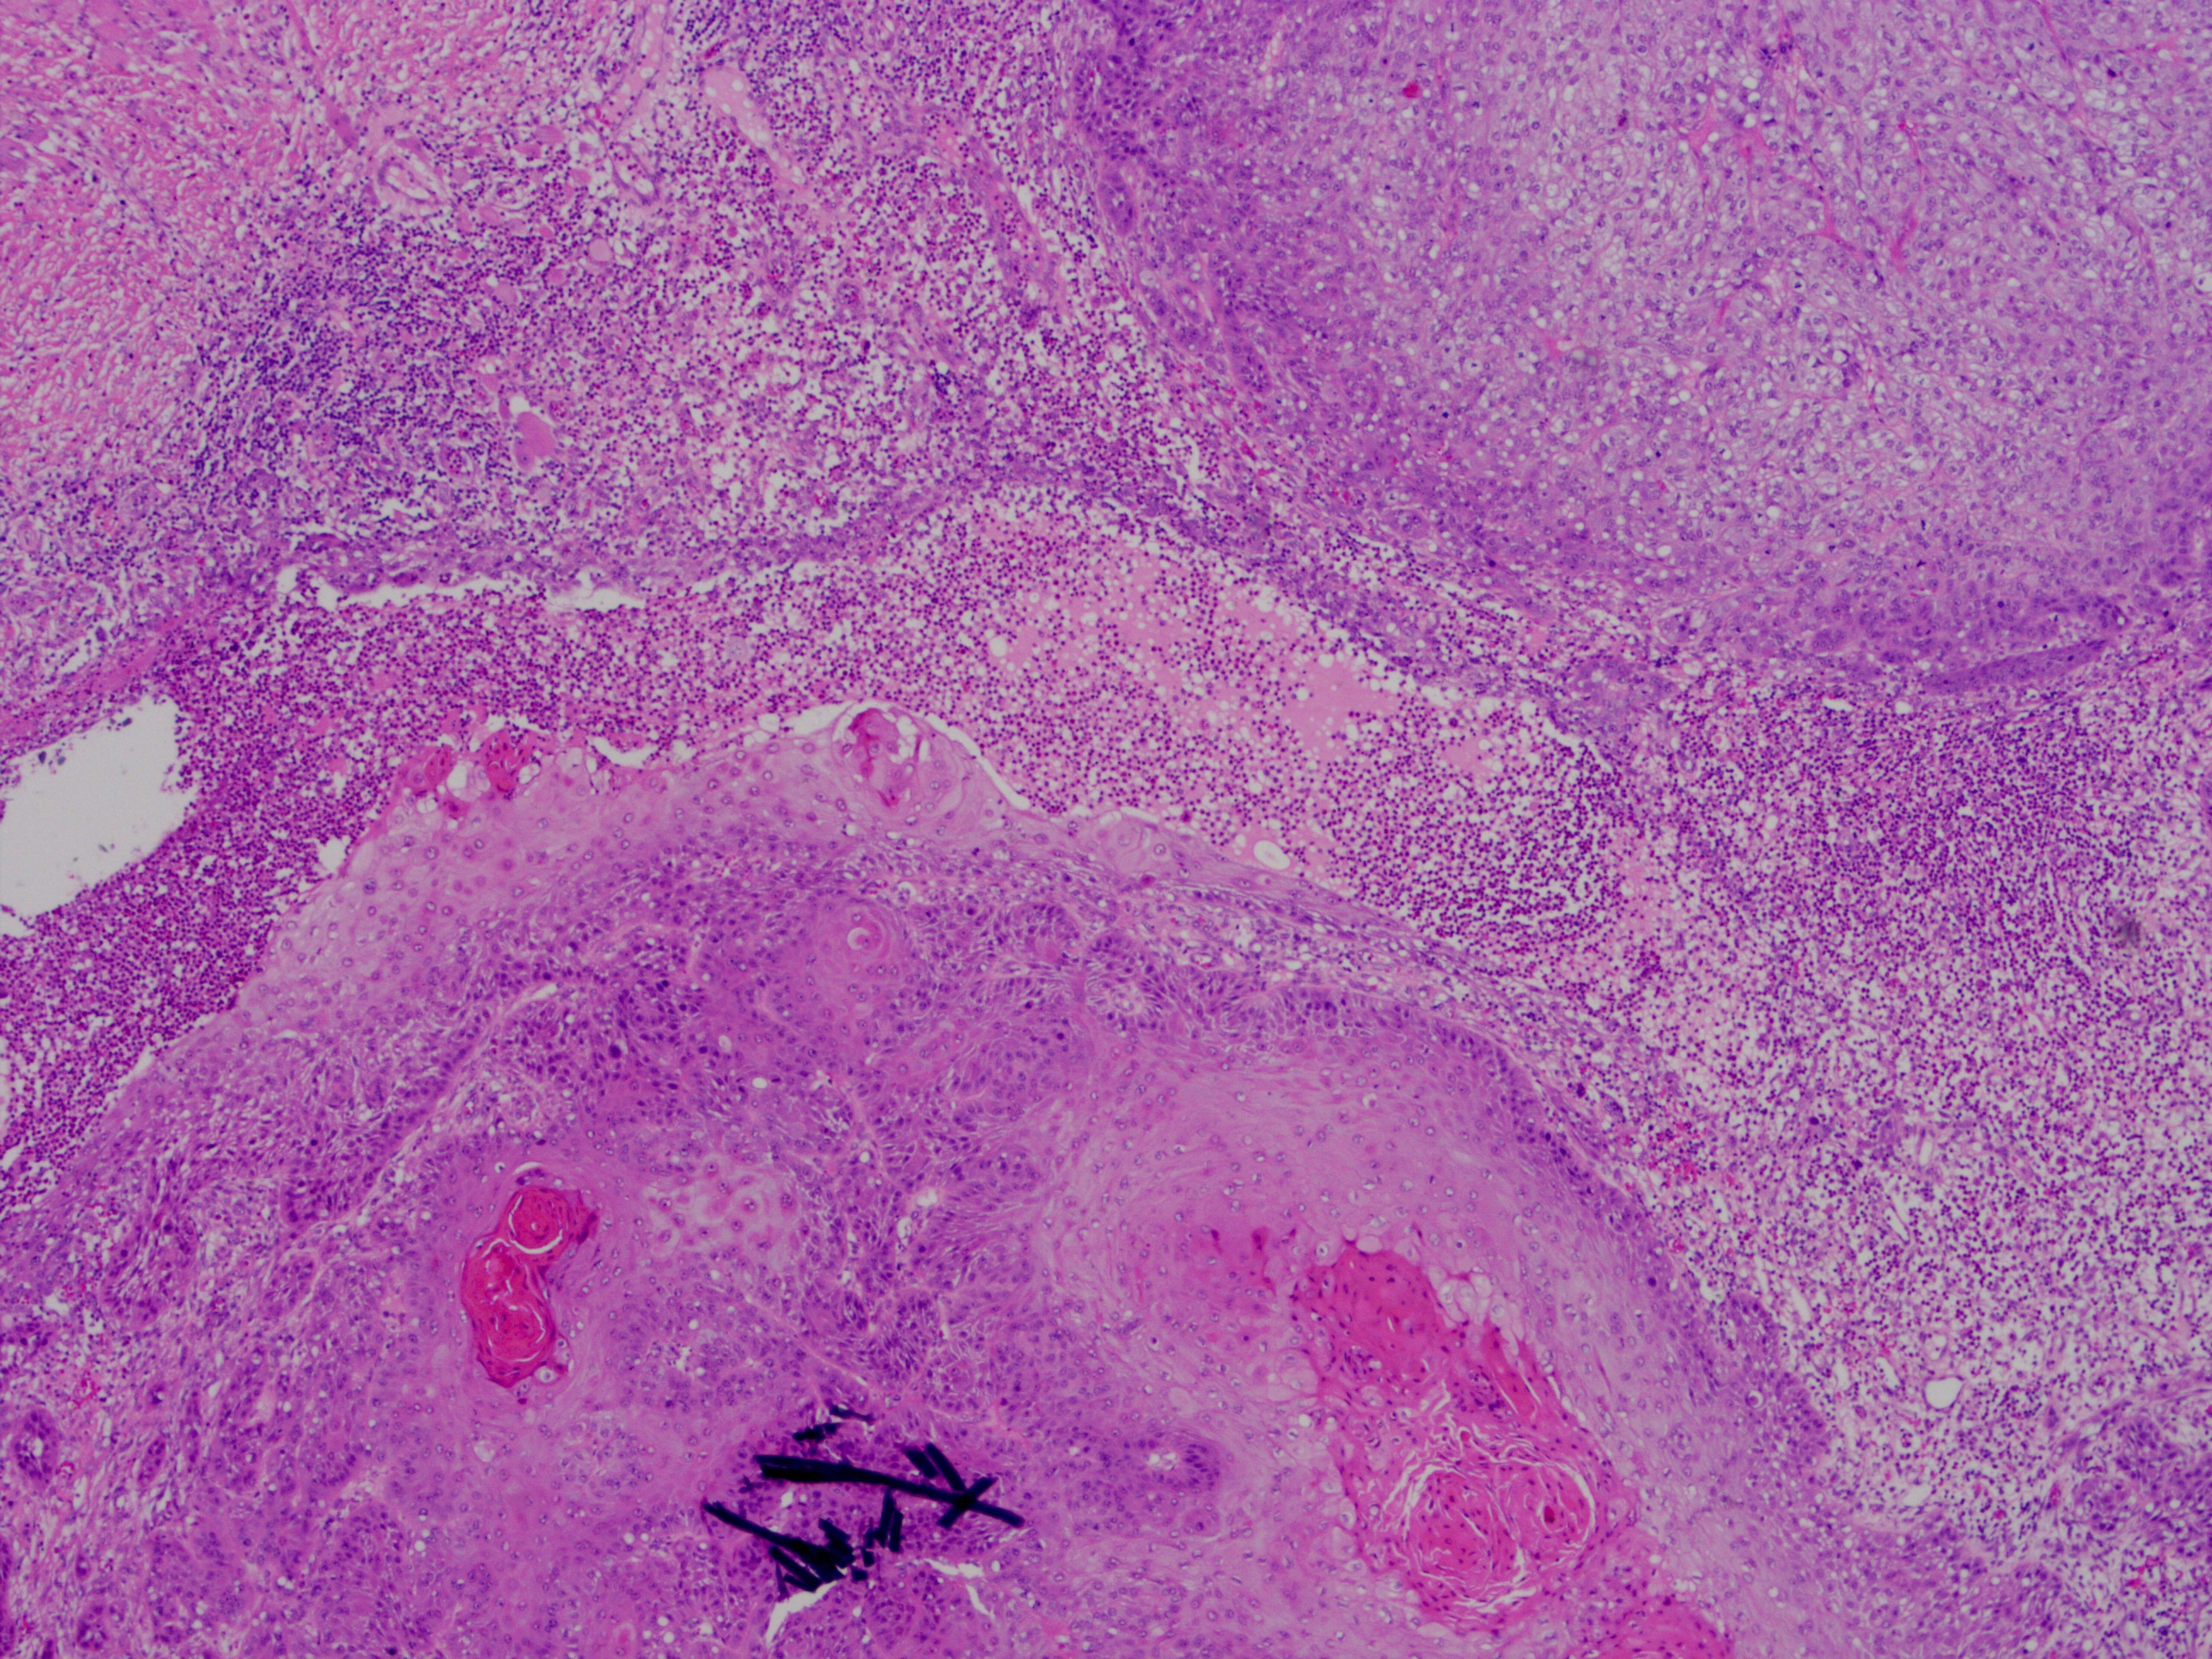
Above: 4× objective.
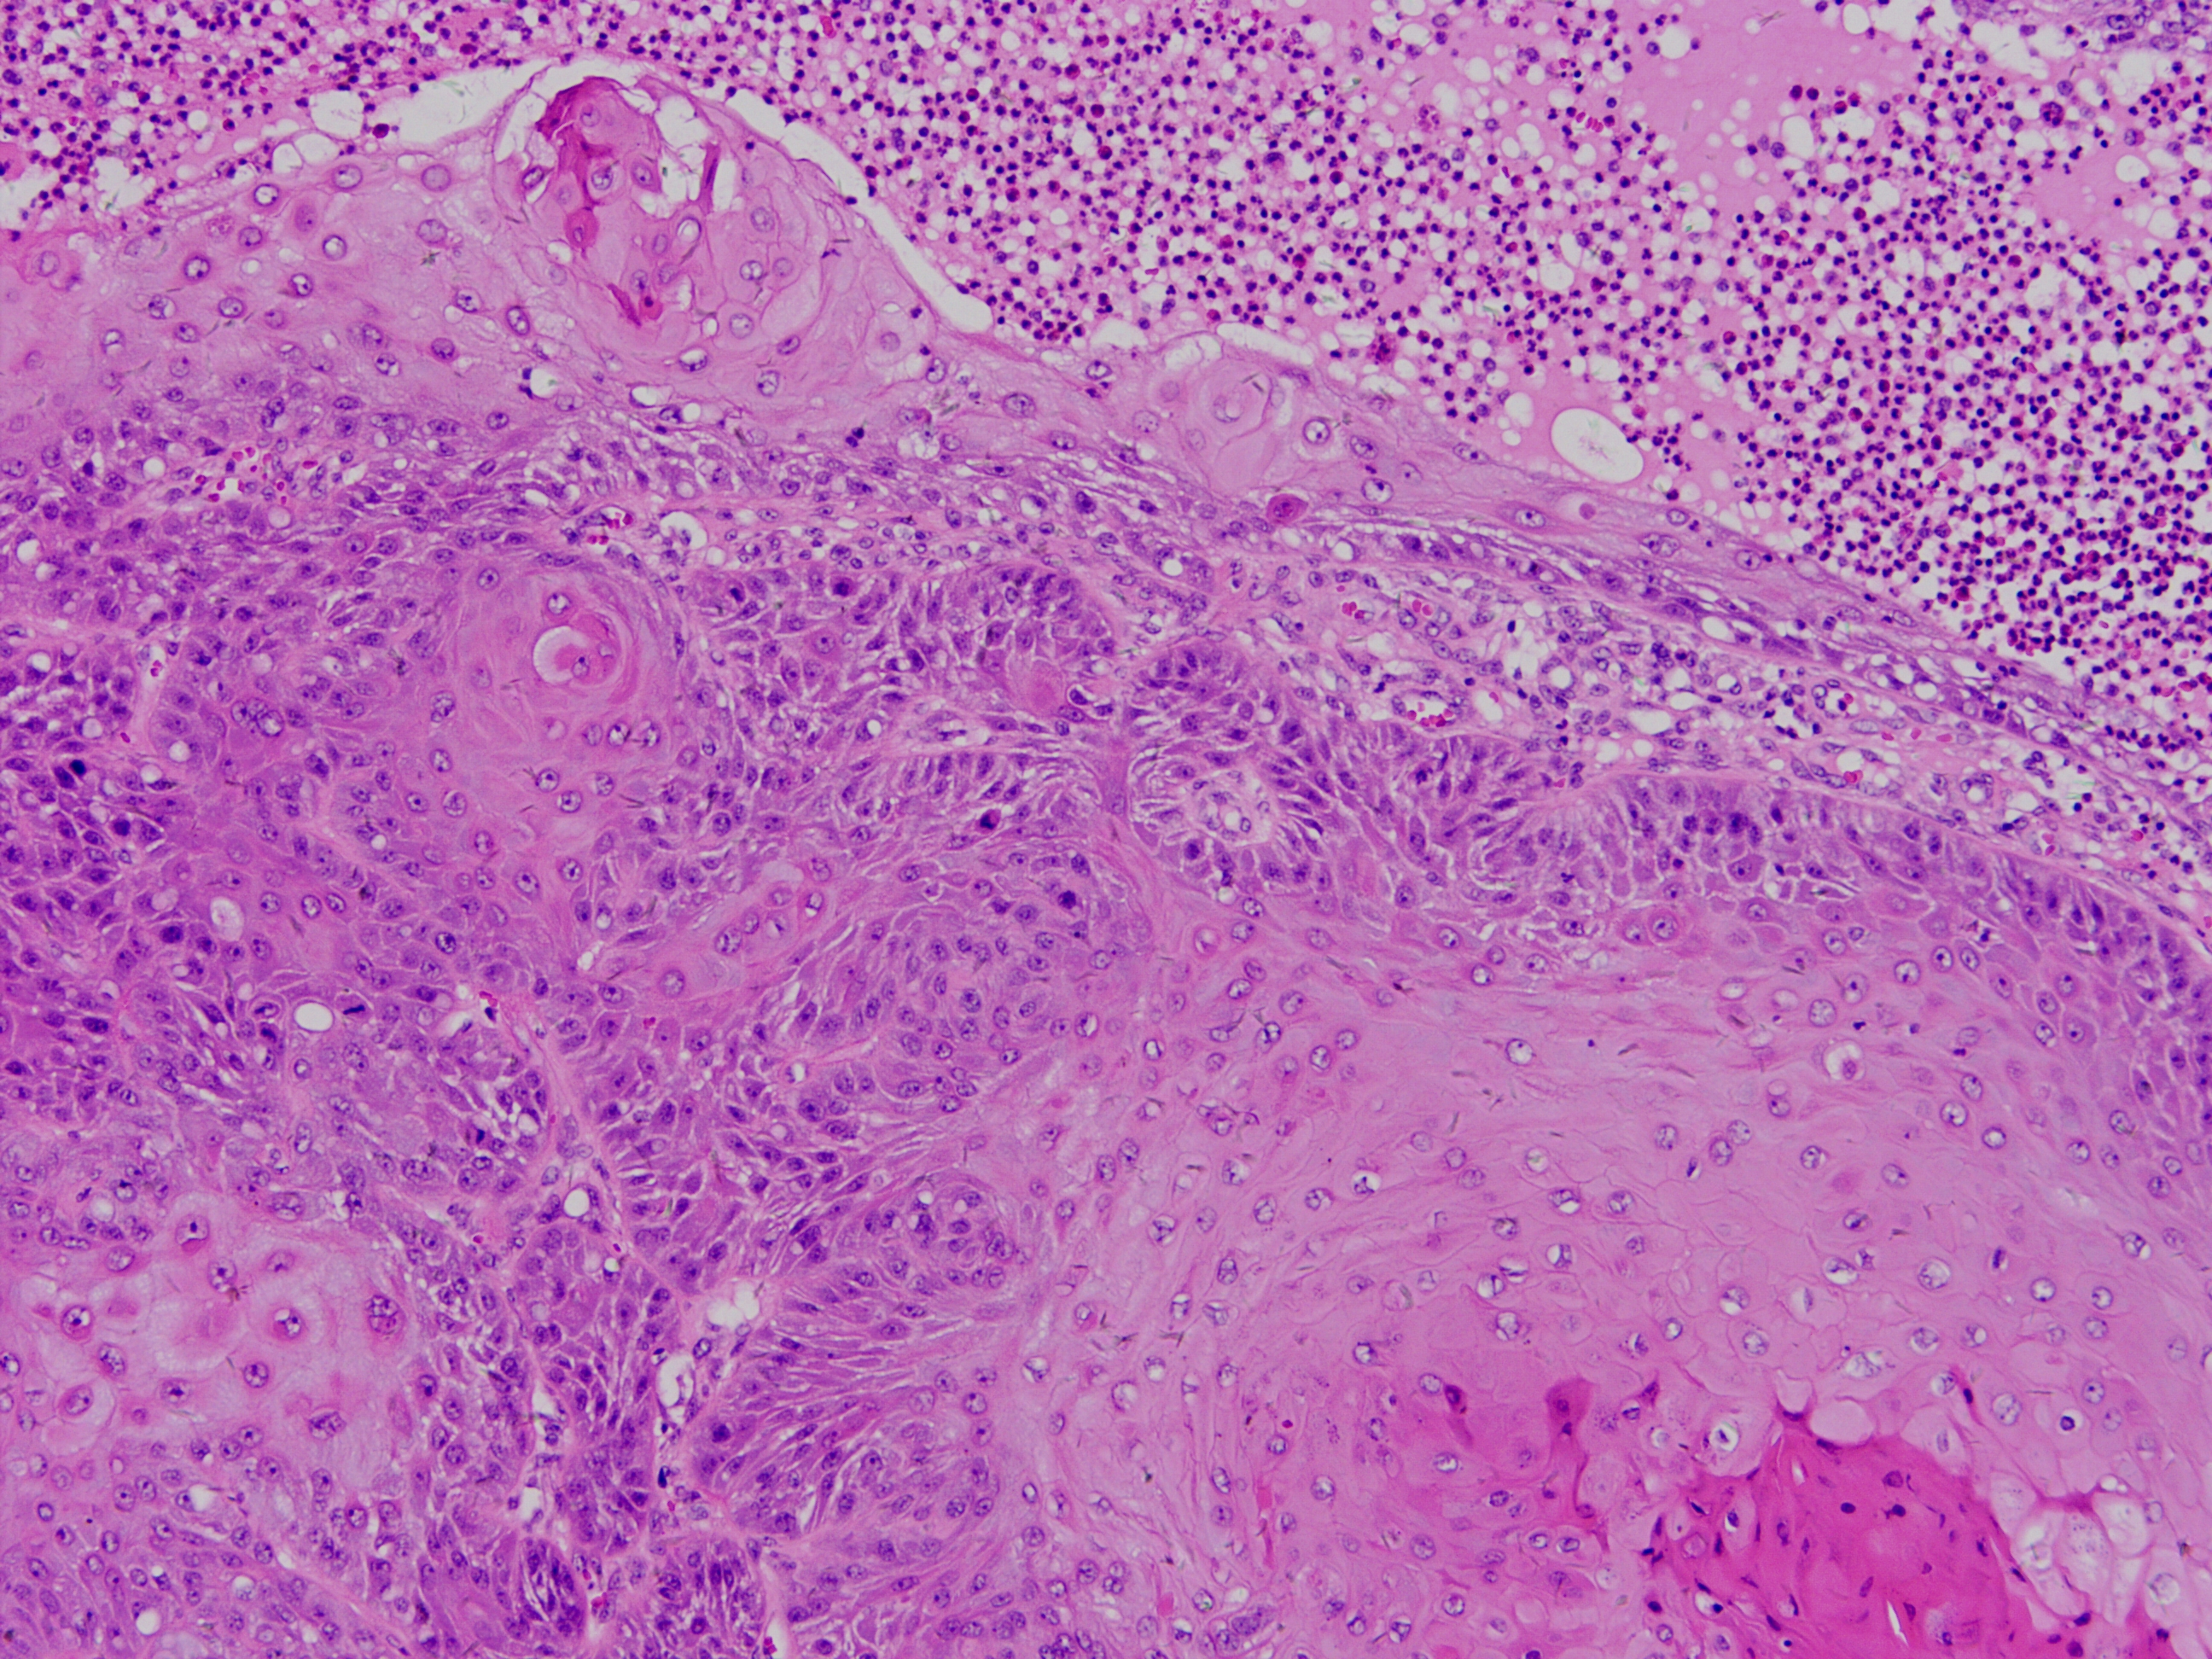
Above: 10× objective.
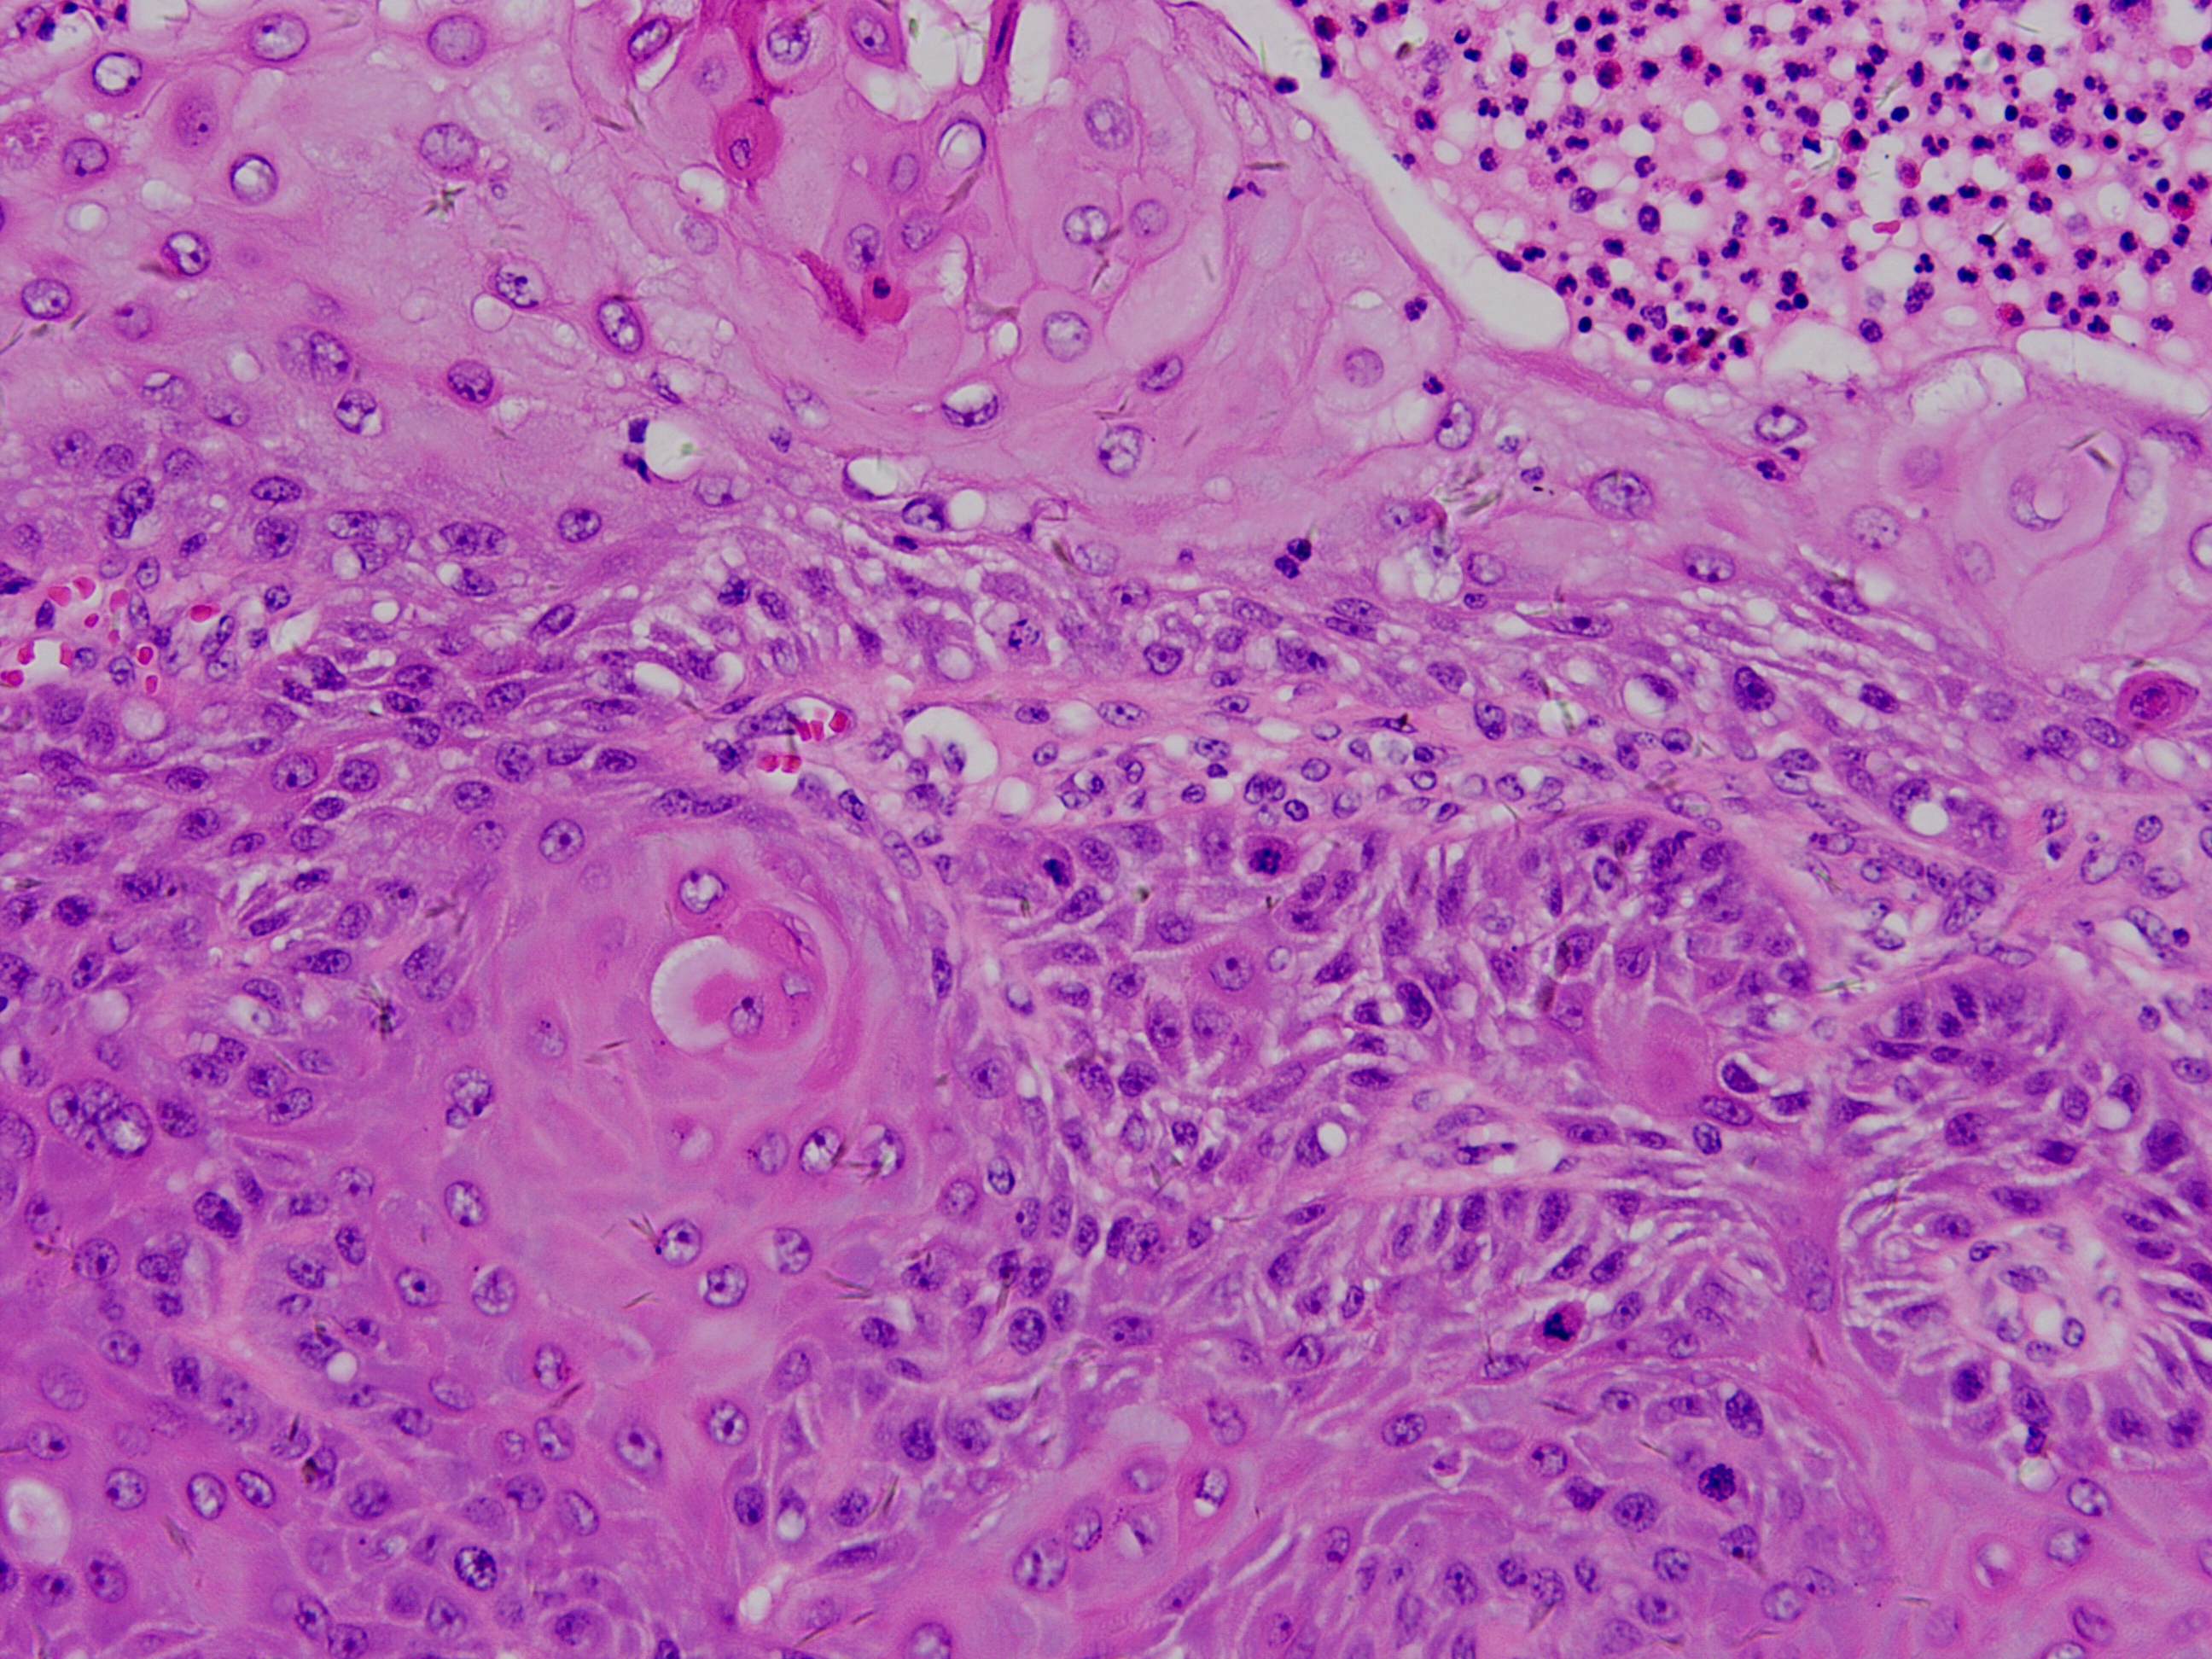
Above: 20× objective.
H&E-stained tissue from a patient who had surgery for a lesion of the tongue. The photos show the core of the tumor.
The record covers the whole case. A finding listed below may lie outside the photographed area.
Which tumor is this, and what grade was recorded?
Moderately differentiated squamous cell carcinoma of the tongue.
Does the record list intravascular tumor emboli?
No.
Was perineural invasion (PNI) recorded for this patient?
No.
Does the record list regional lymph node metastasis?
No.
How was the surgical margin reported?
Negative.